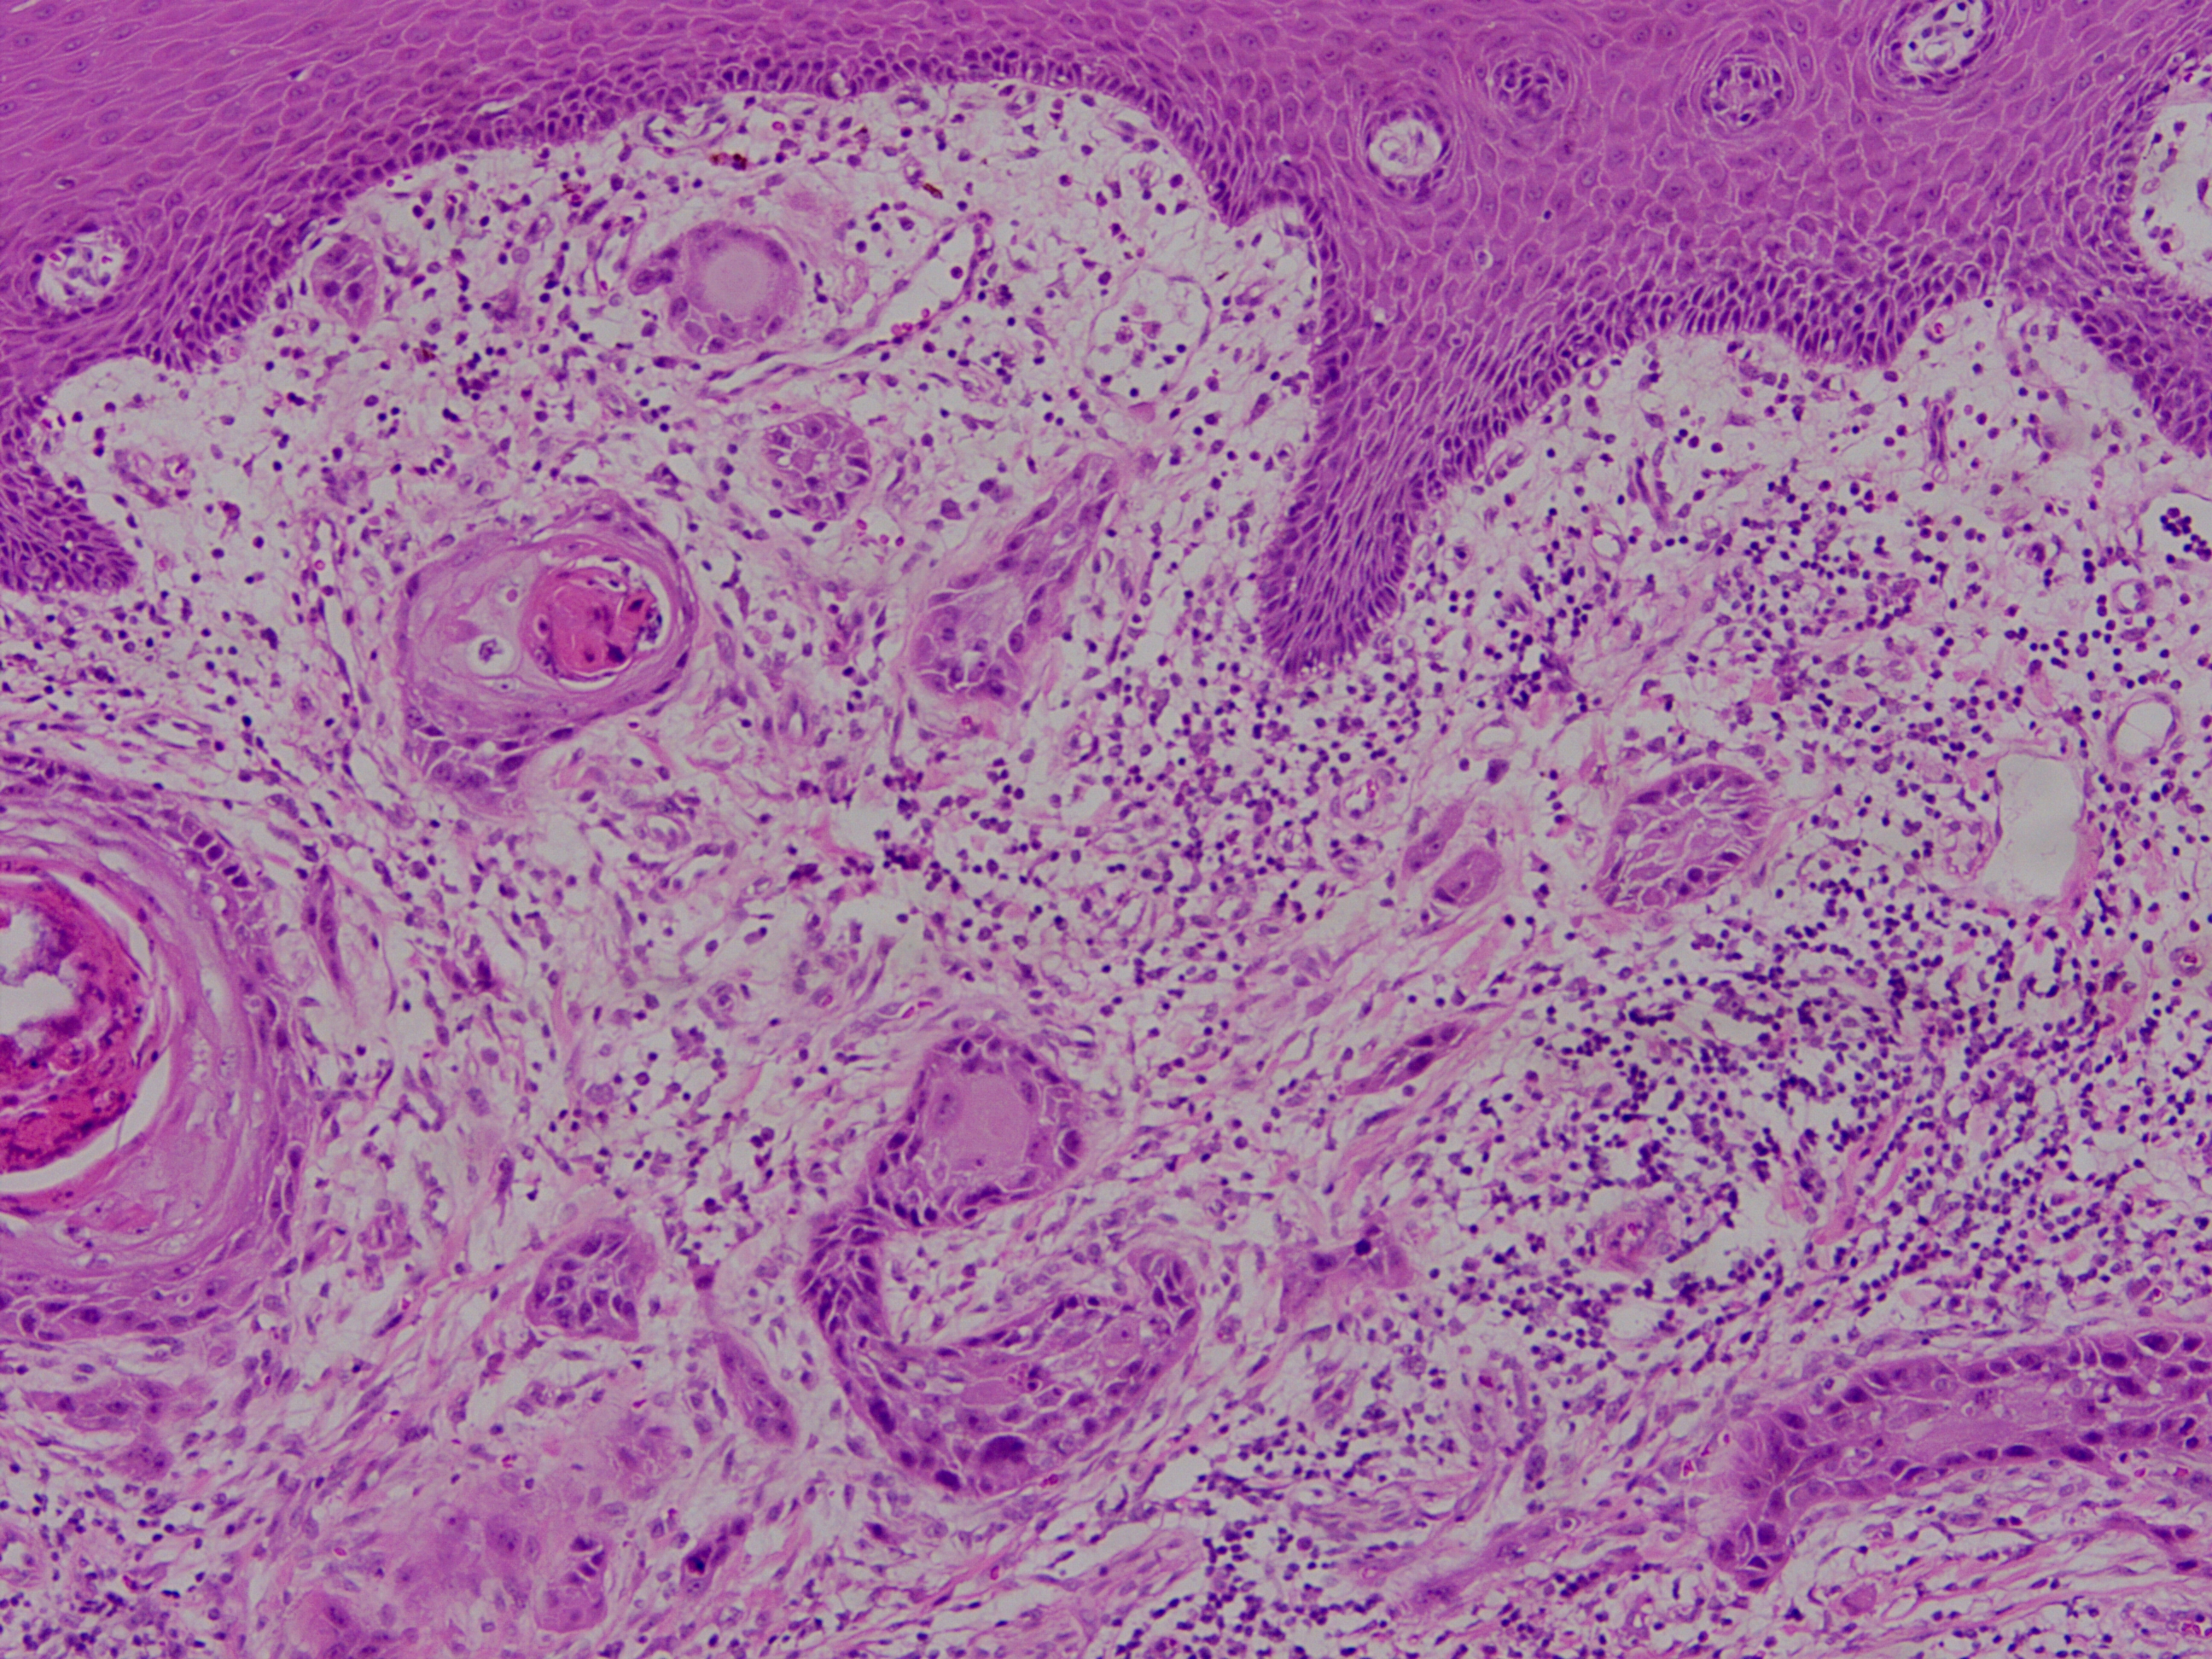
Above: 10× objective.
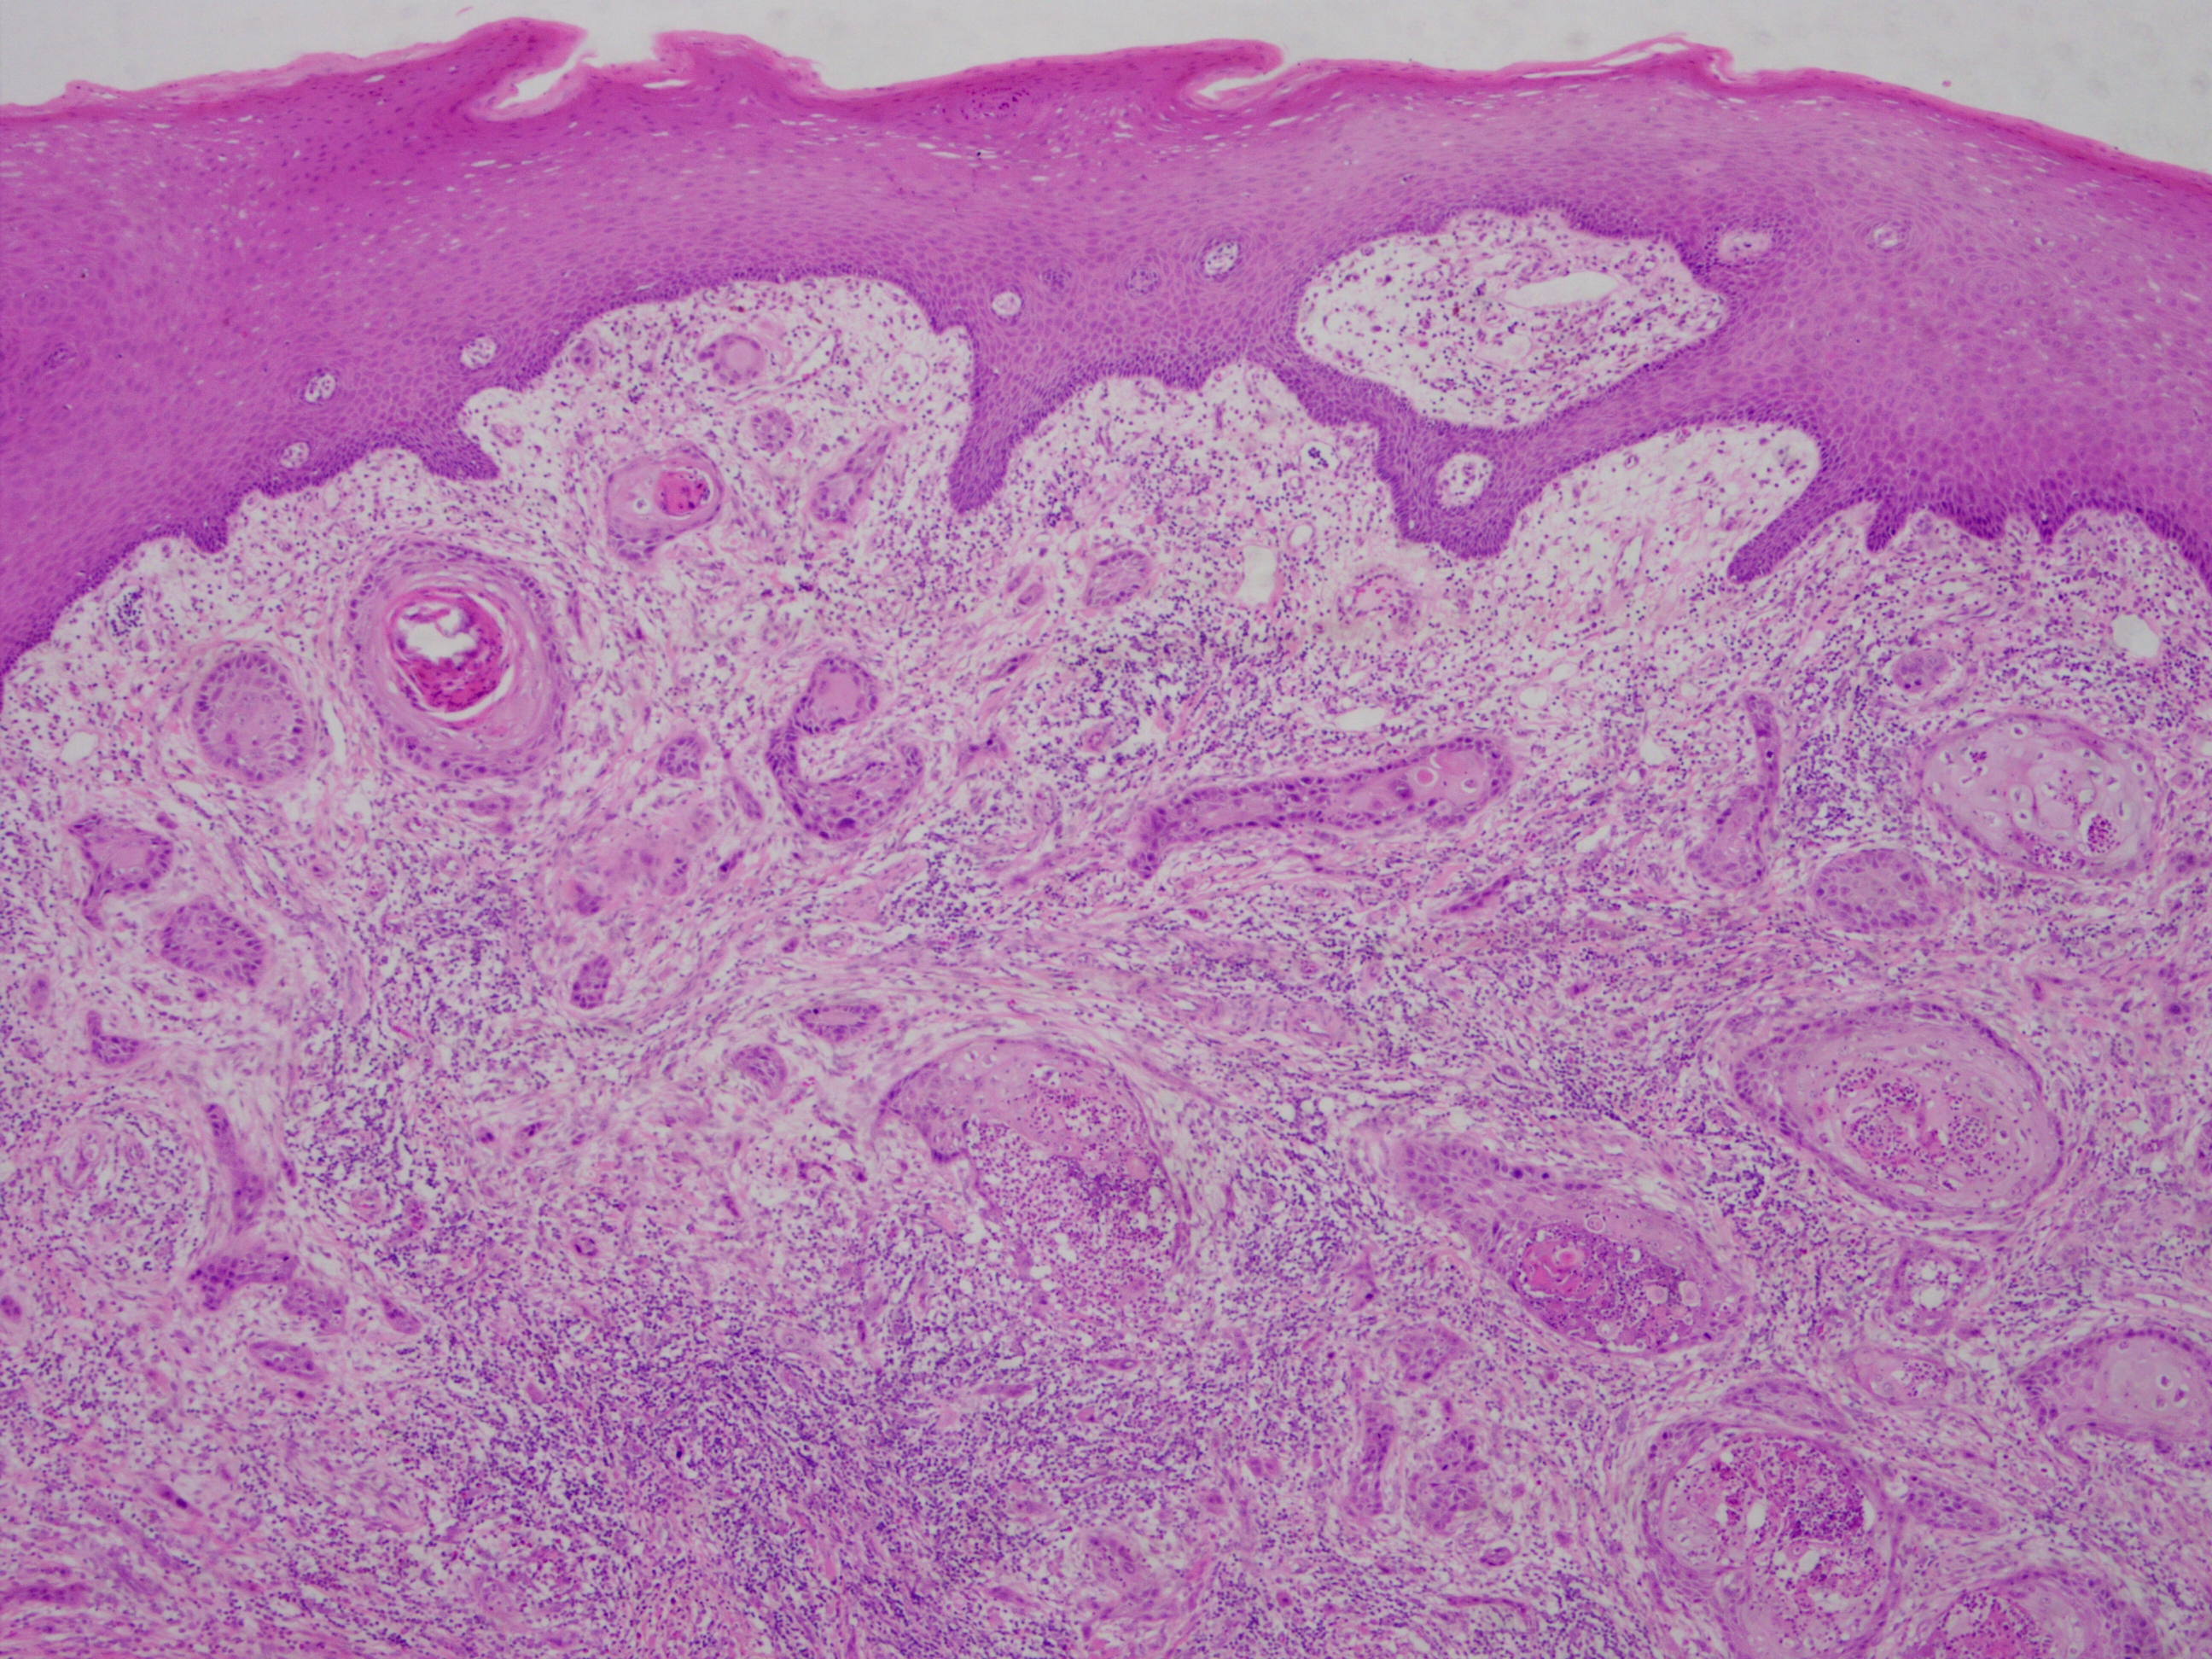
Above: 4× objective.
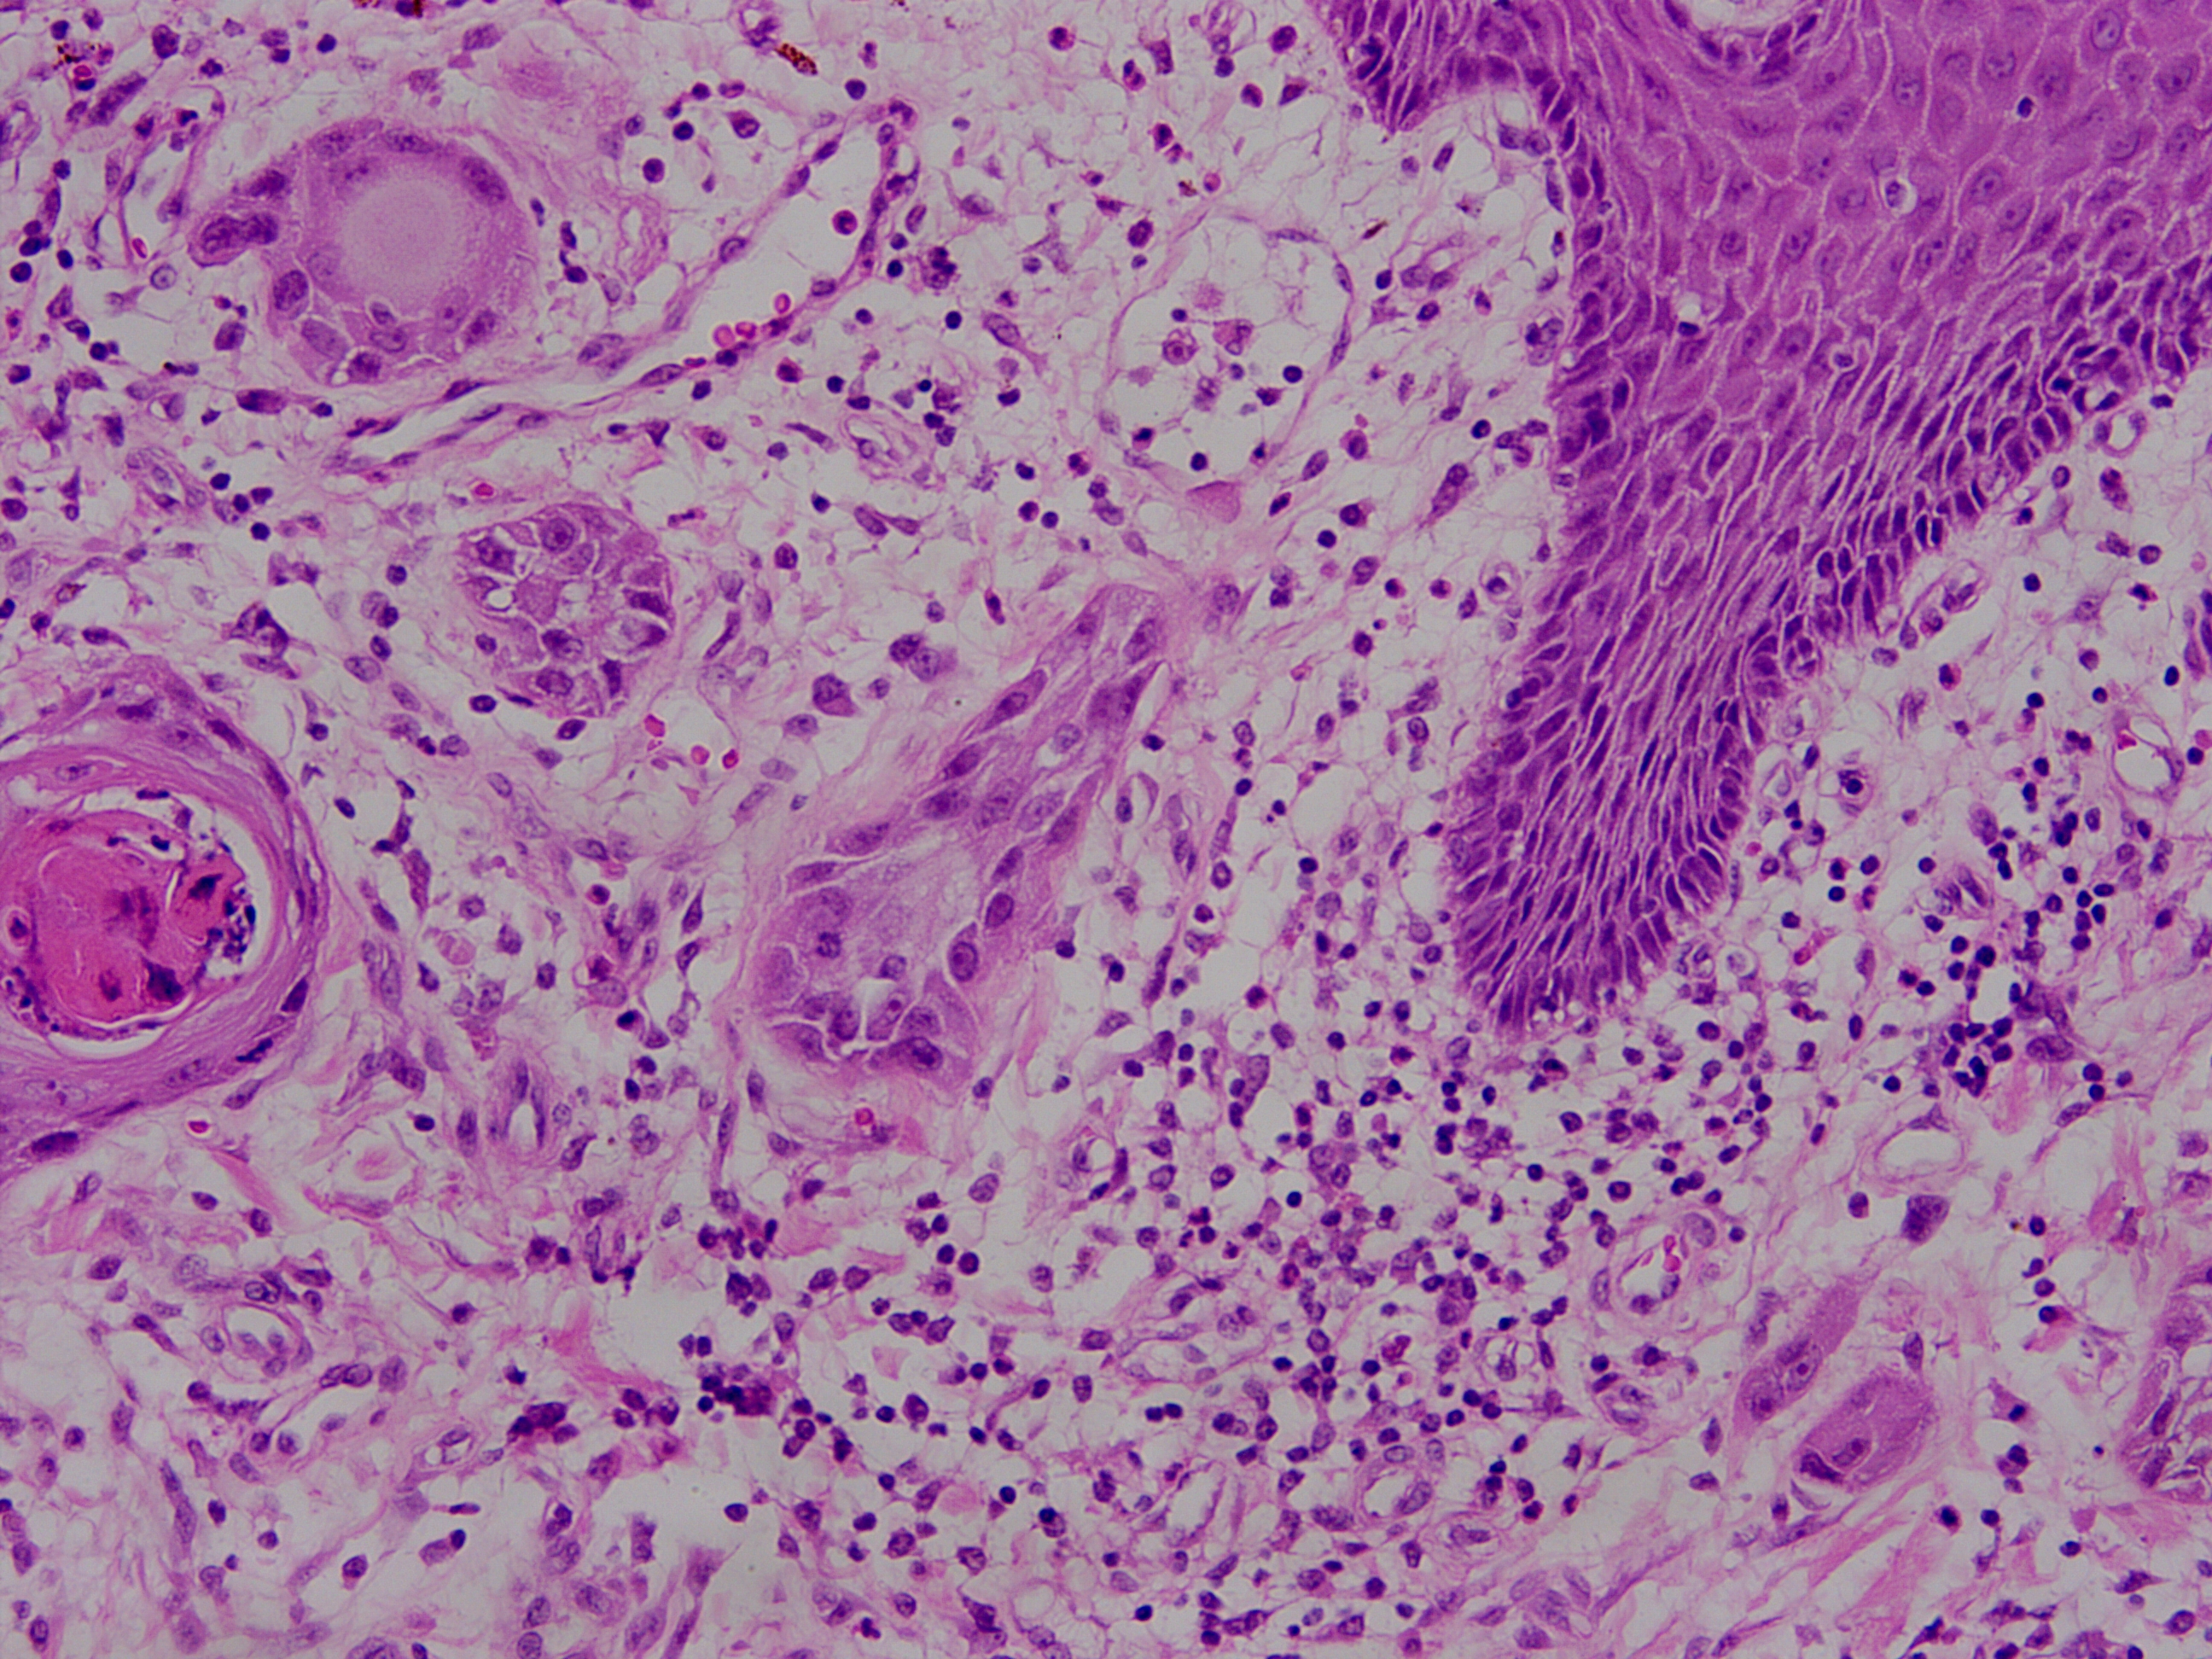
Above: 20× objective.
H&E-stained tissue from a patient who had surgery for a lesion of the tongue. The photos show the lesion.
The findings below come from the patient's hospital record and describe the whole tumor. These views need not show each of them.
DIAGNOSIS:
Moderately differentiated squamous cell carcinoma of the tongue.
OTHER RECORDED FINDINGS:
The record does not list perineural invasion (PNI), vascular invasion or metastasis to head and neck lymph nodes. The record gives the resection margin as negative.